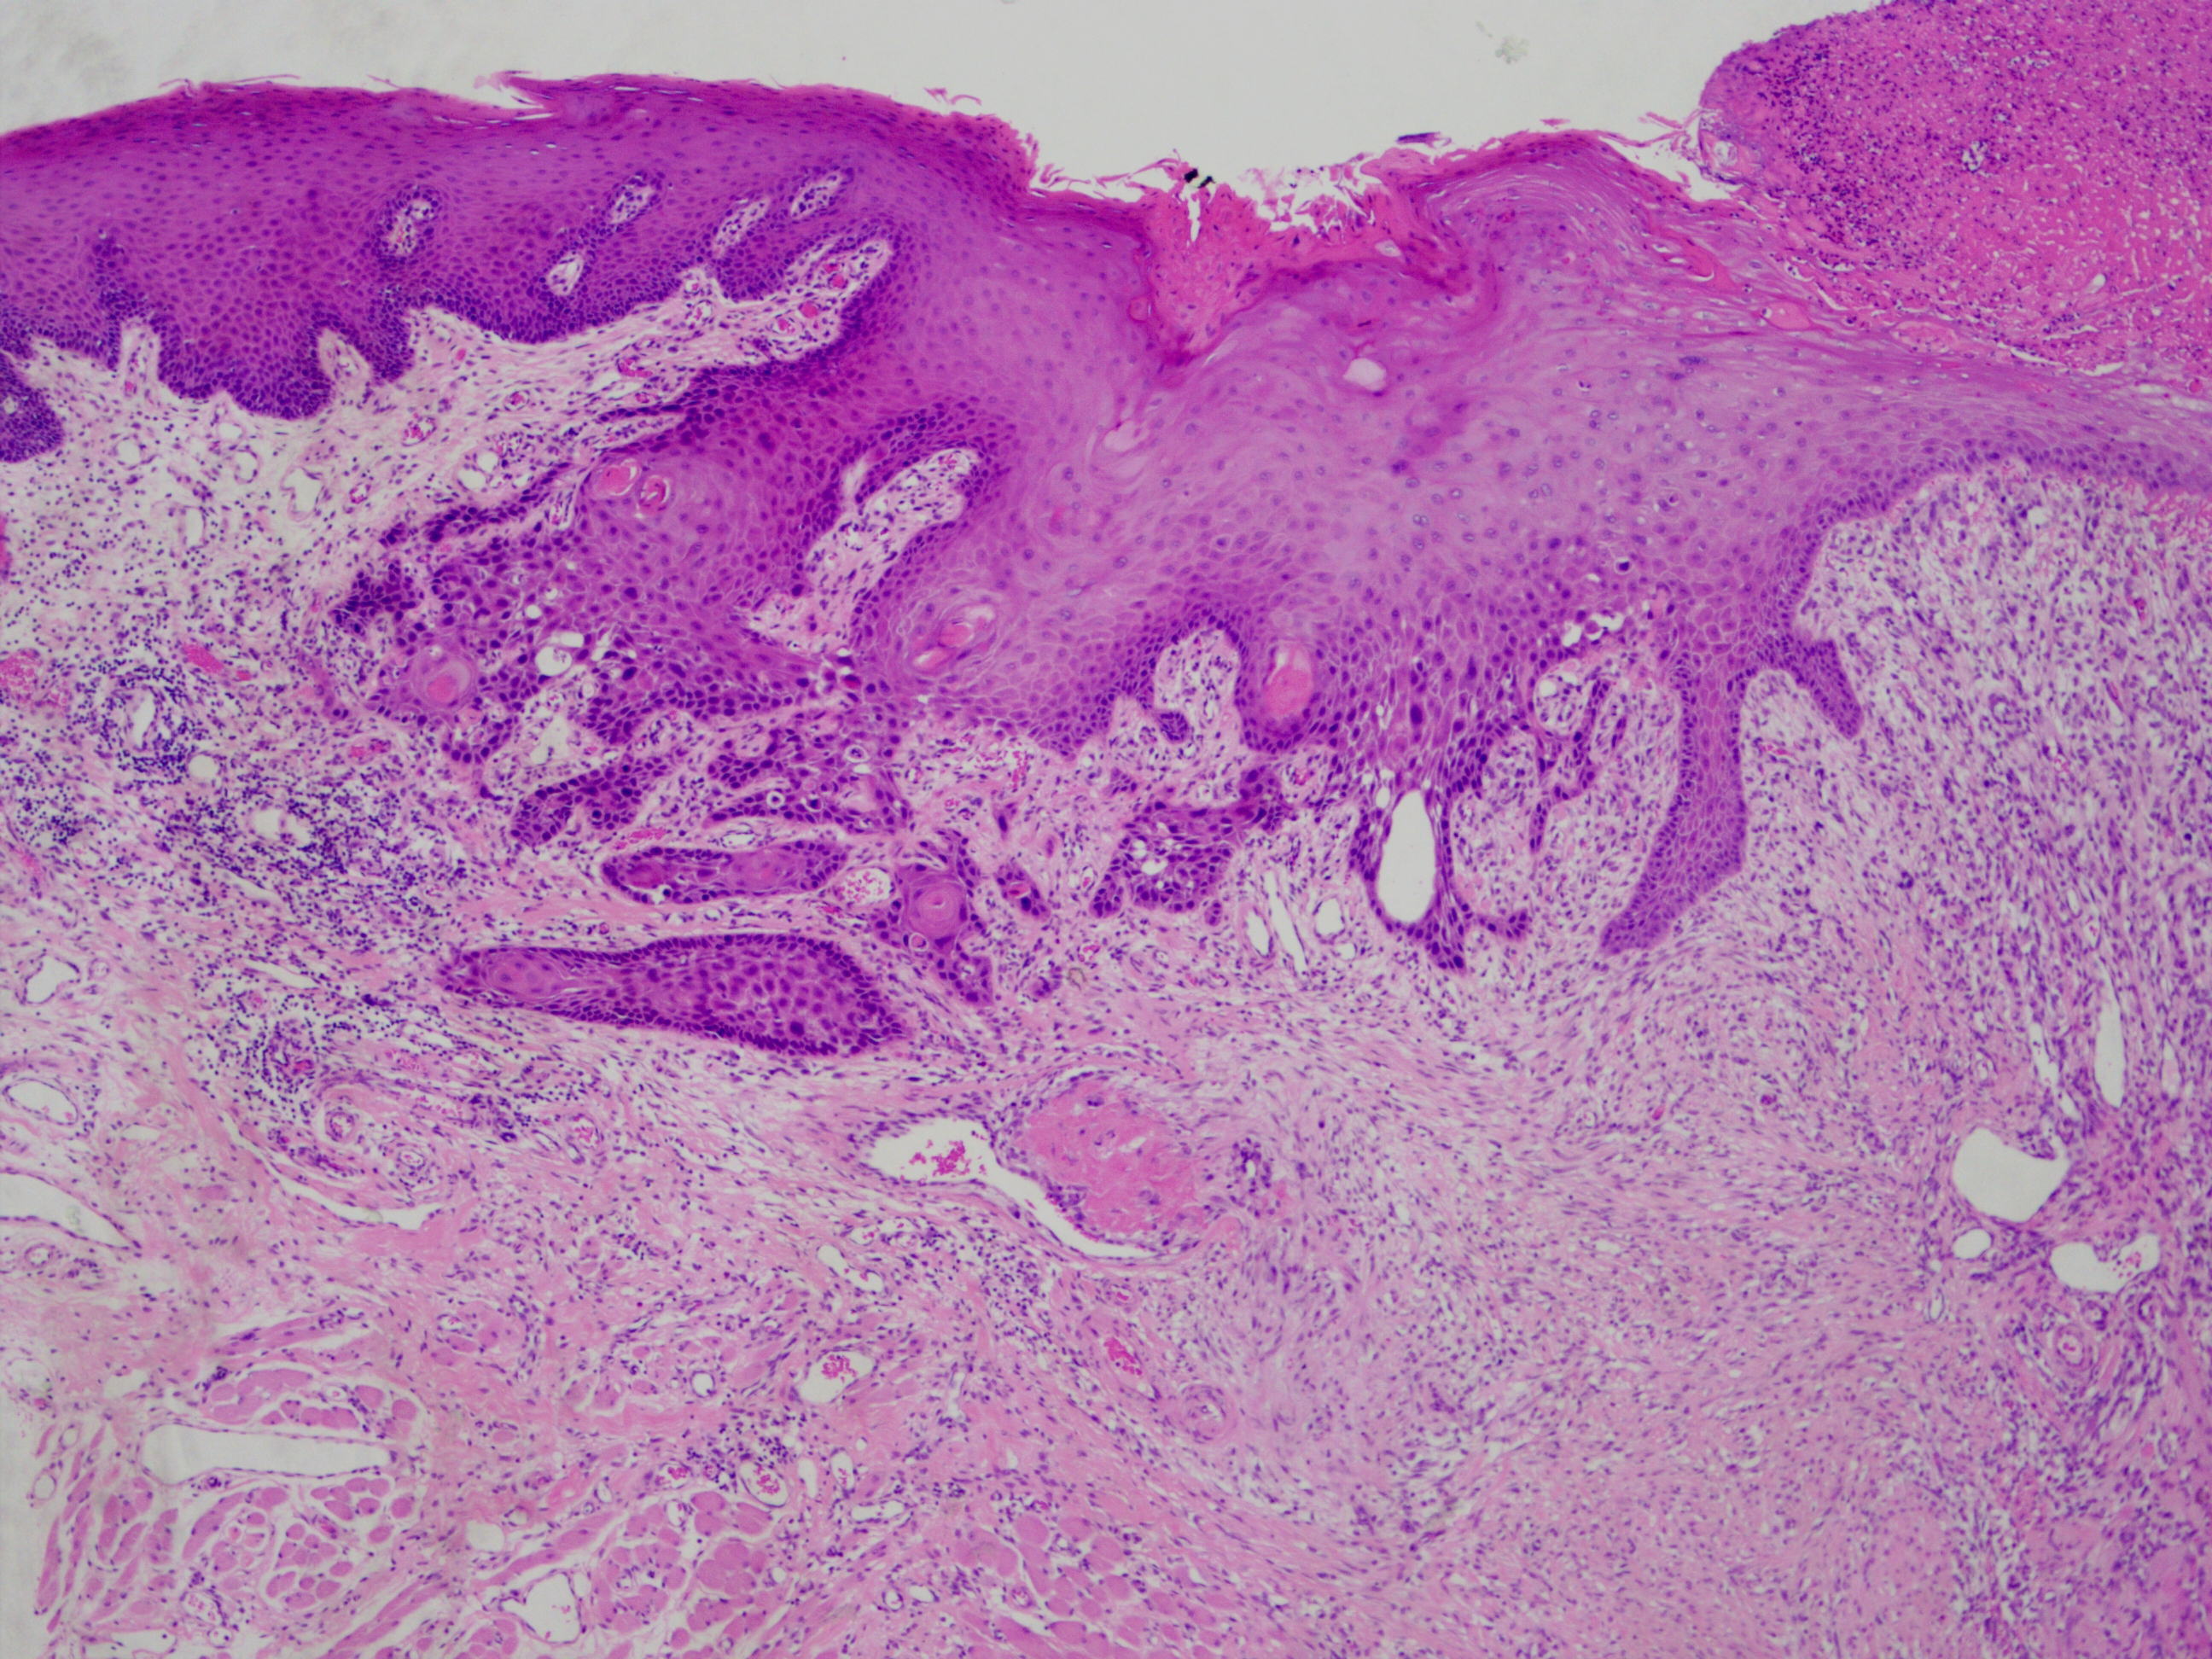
View 1: original magnification x40.
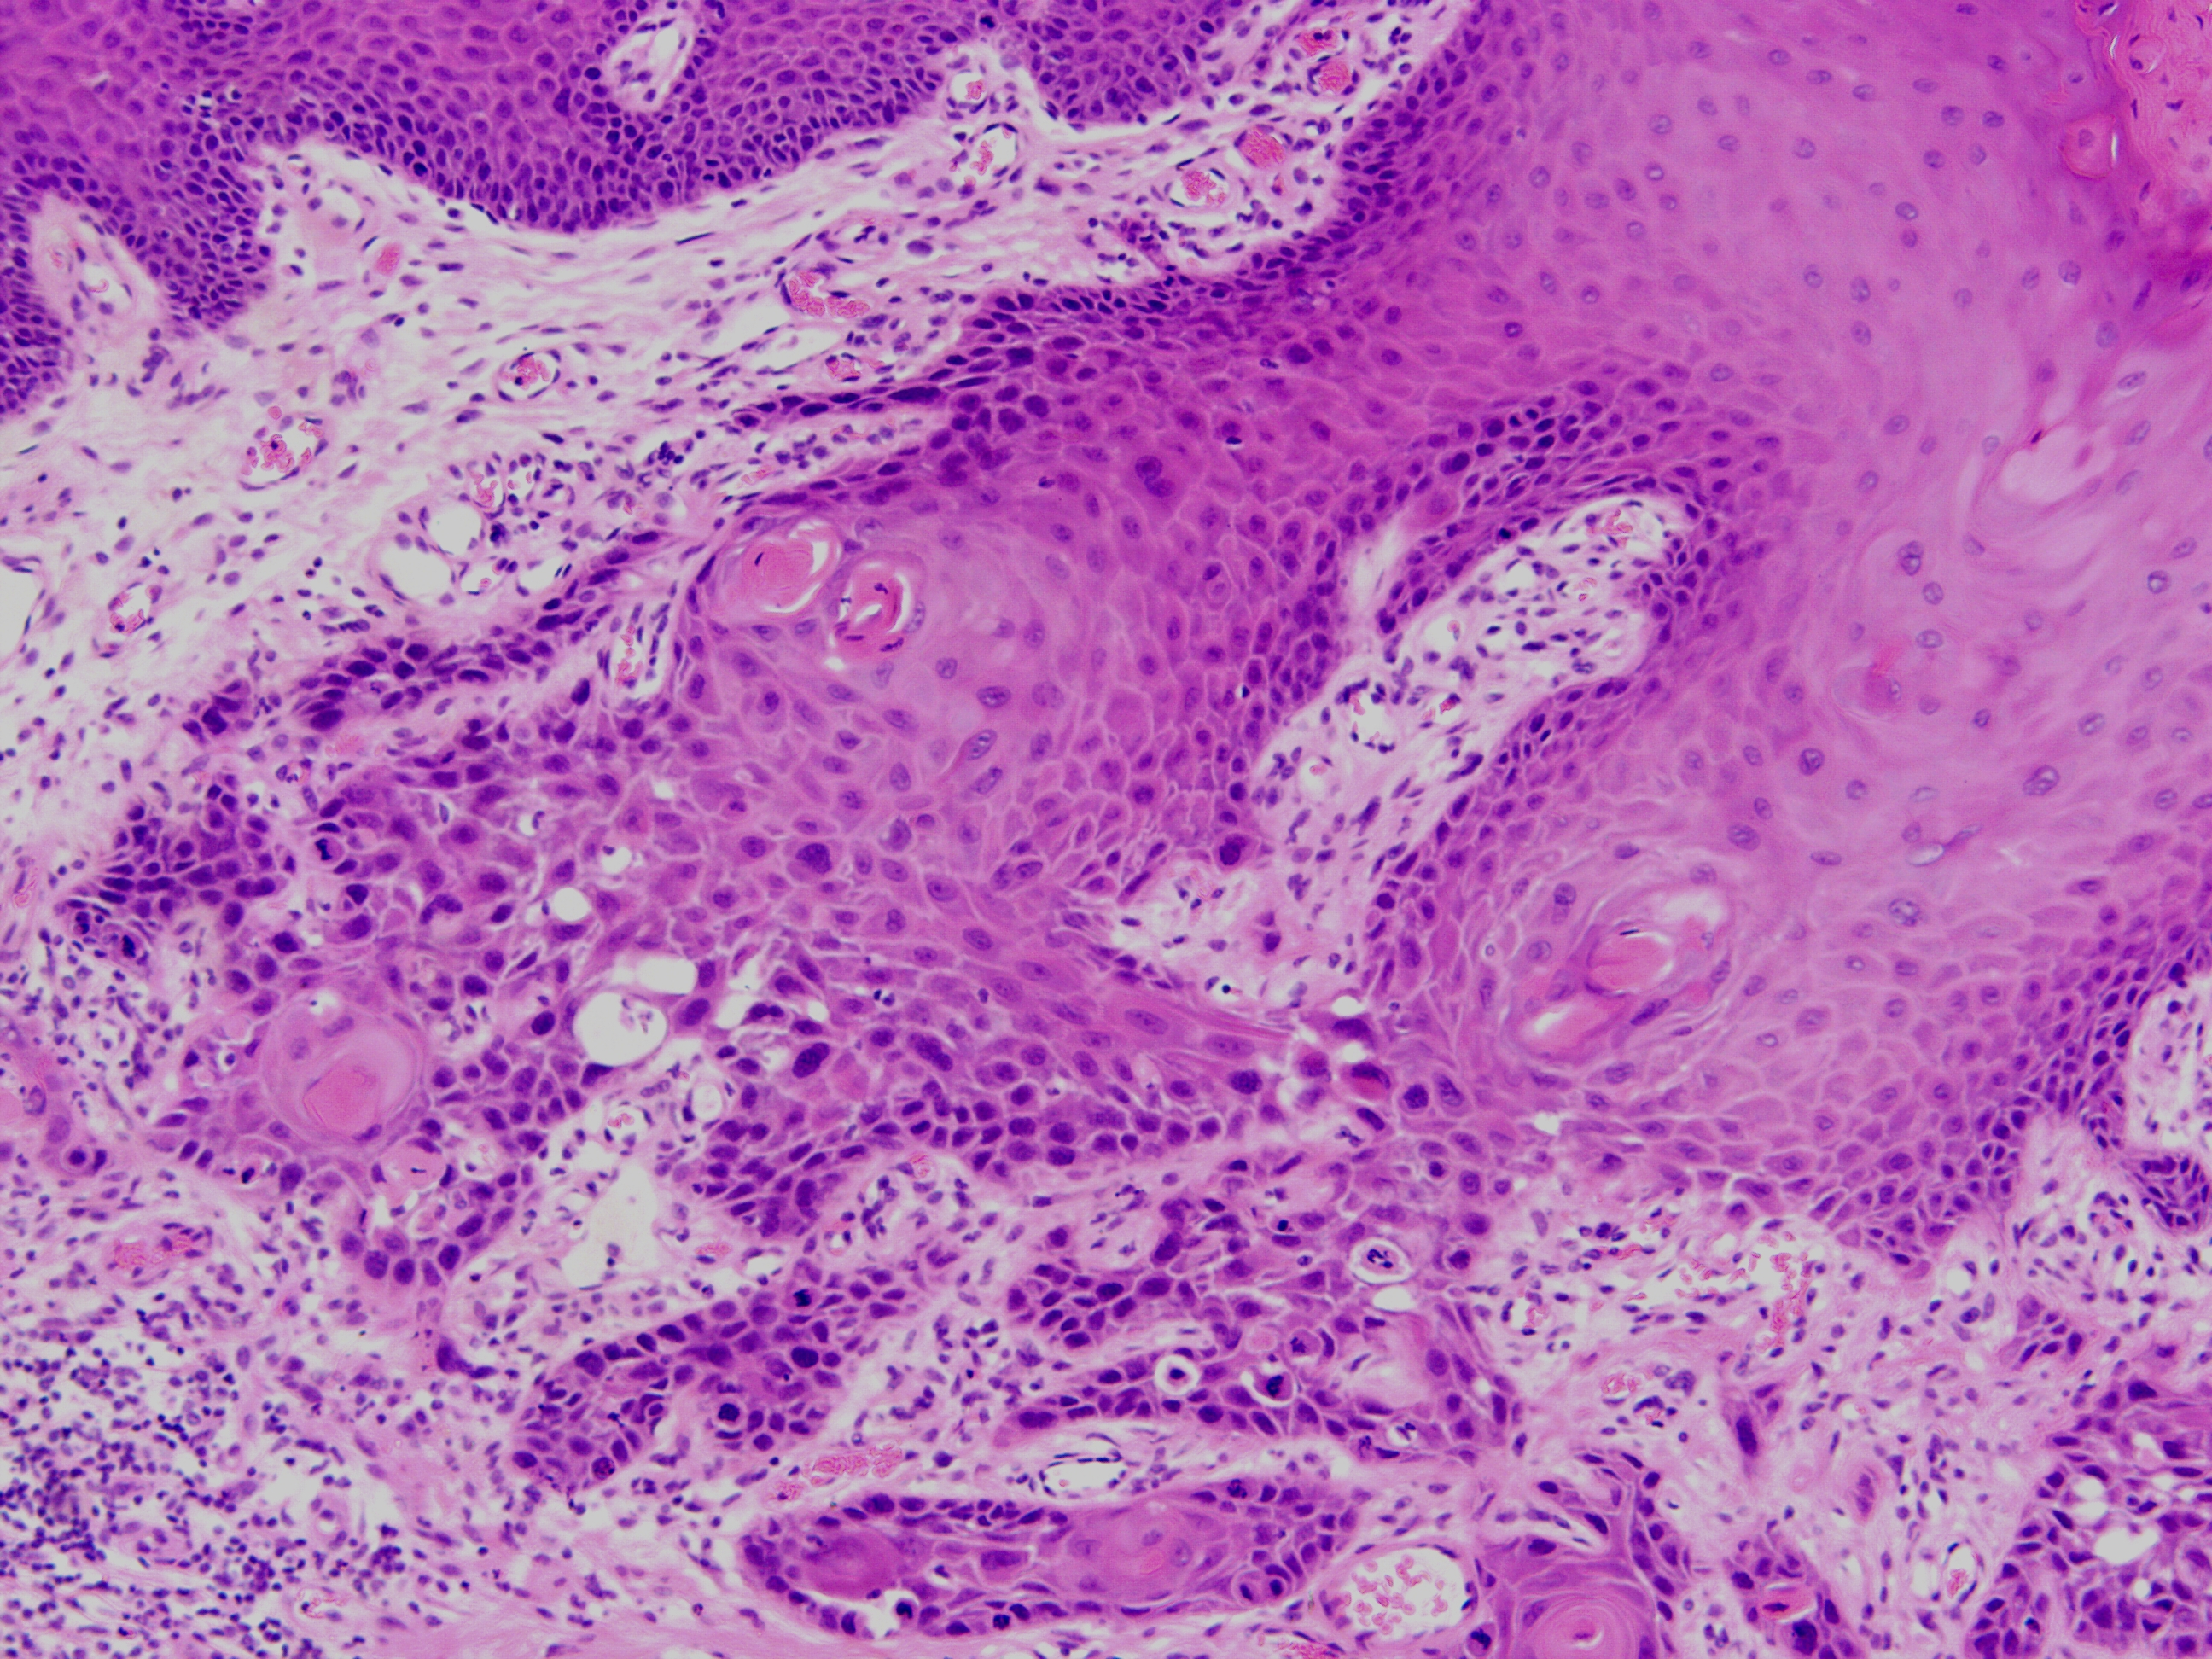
View 2: original magnification x100.
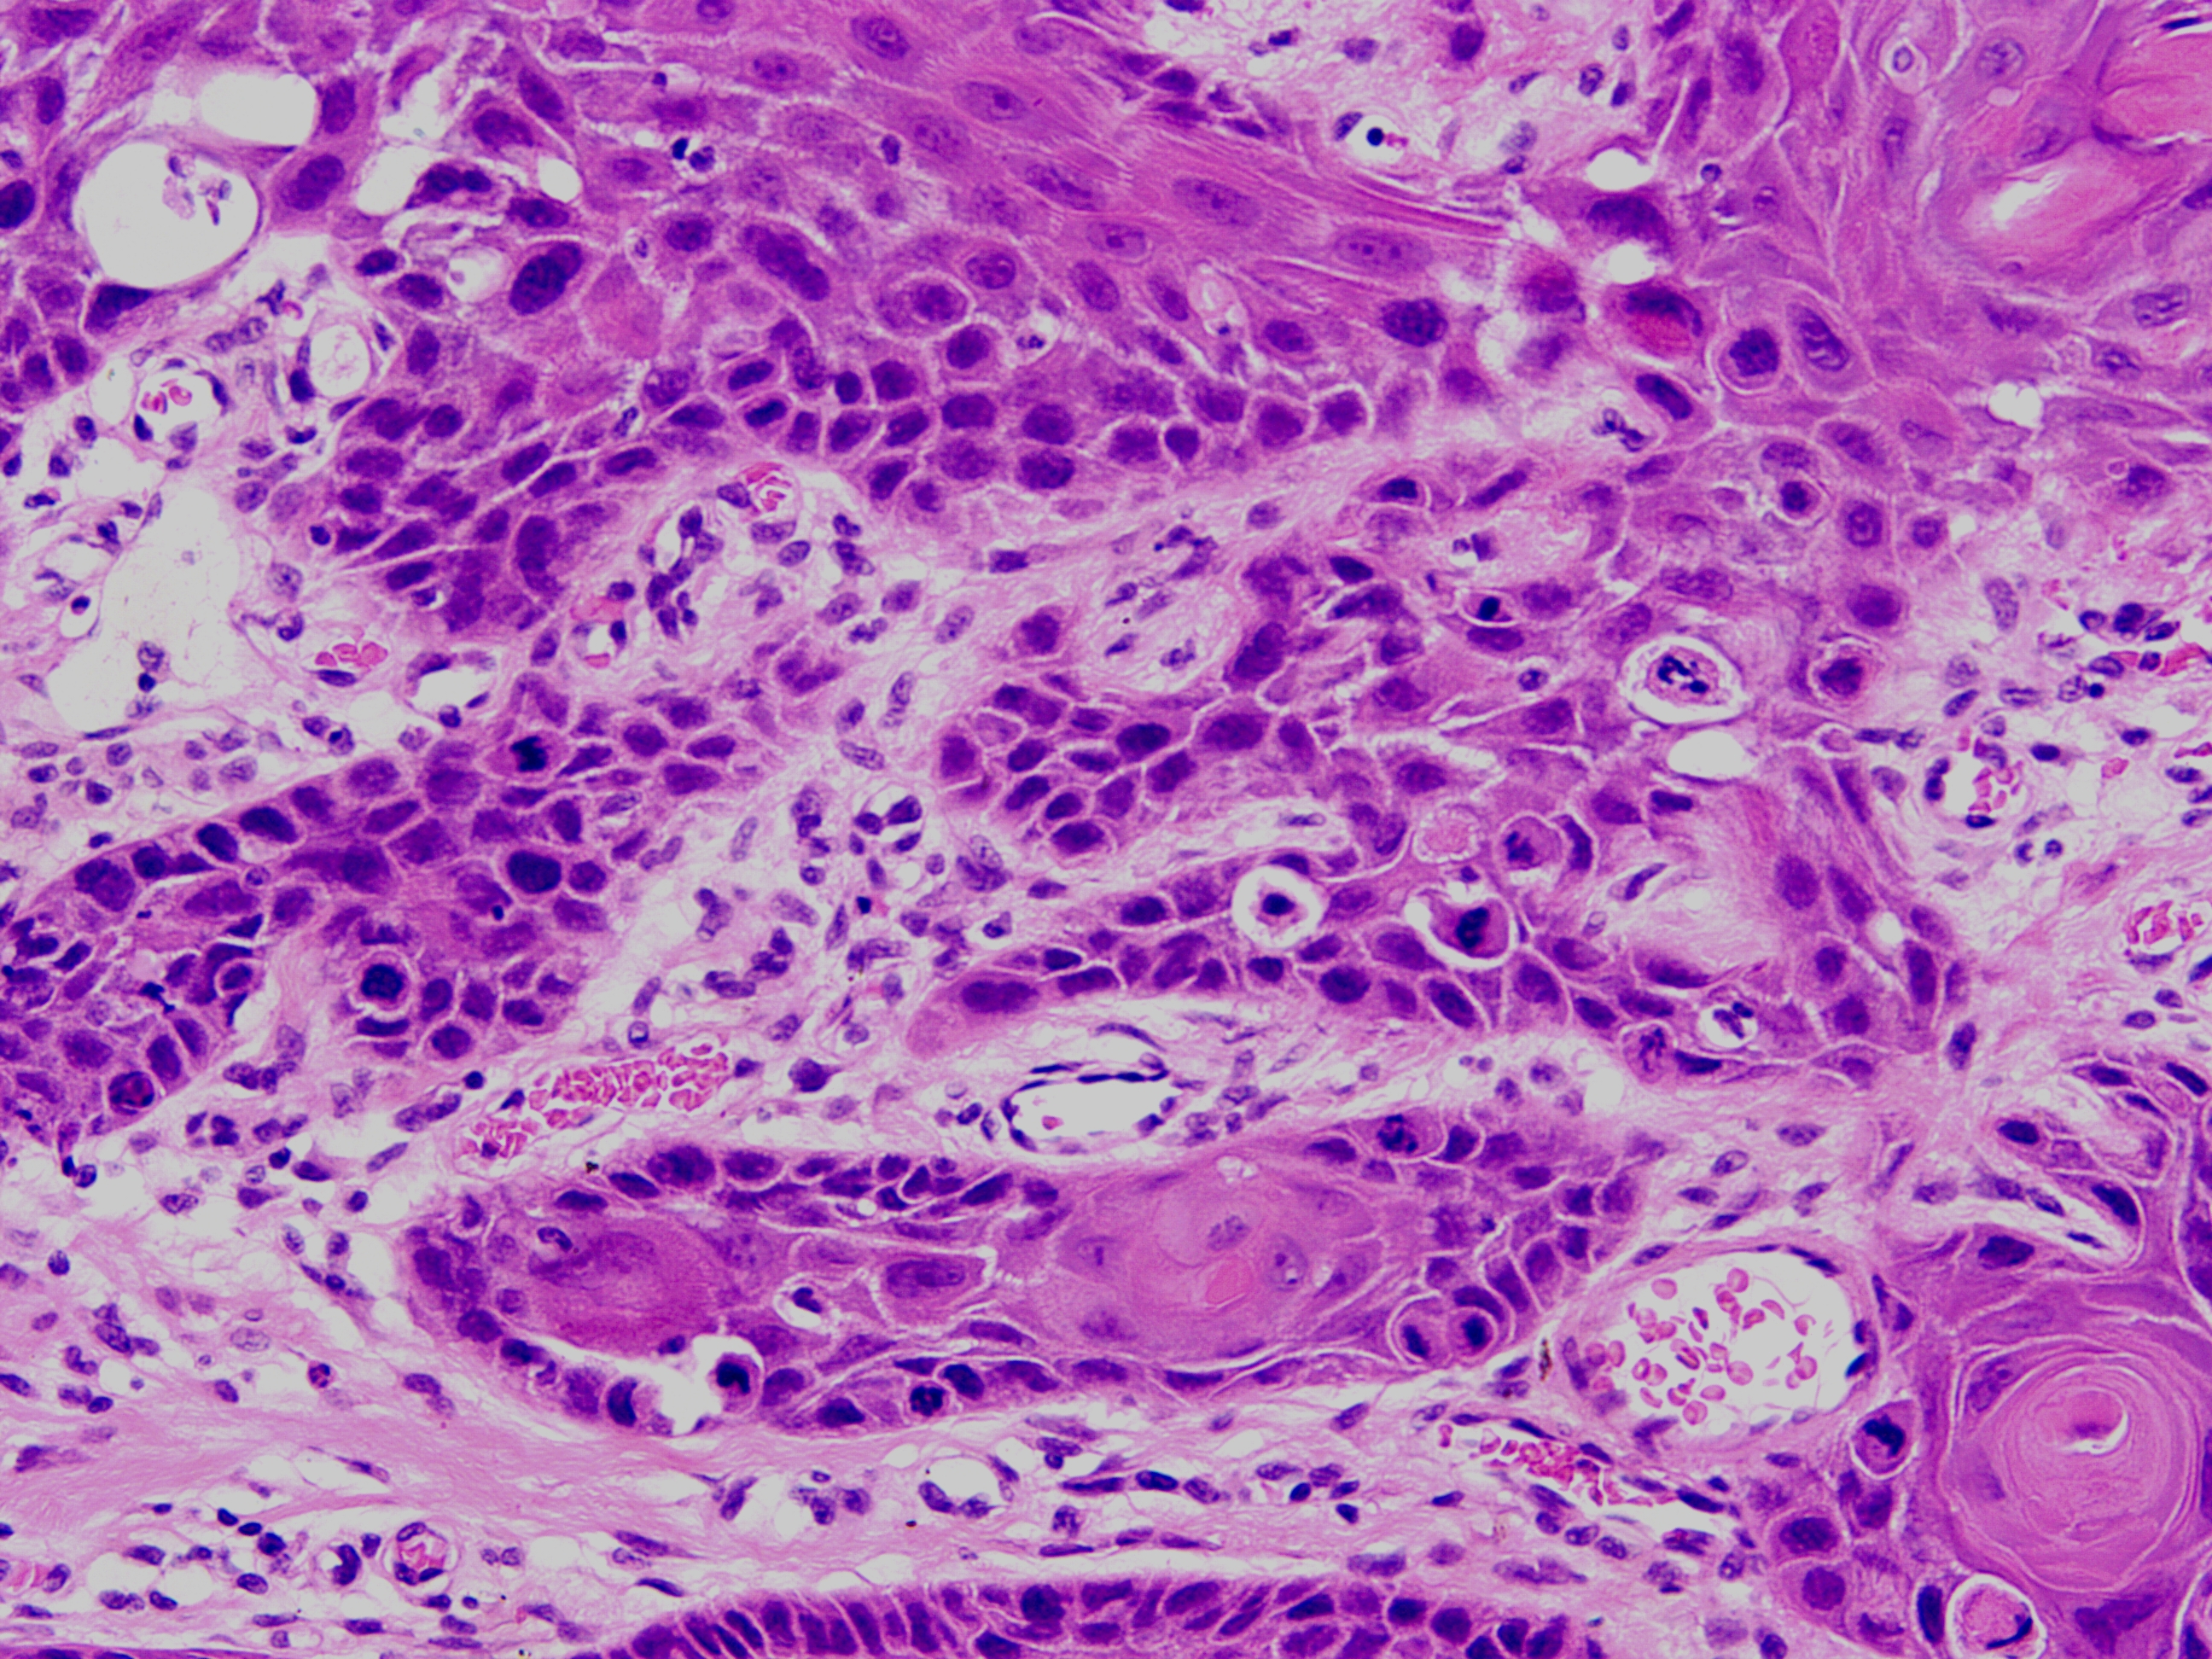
View 3: original magnification x200.
Paraffin section from the tongue, H&E: three views of one area from the lesion.
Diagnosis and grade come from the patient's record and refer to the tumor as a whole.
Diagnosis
Squamous cell carcinoma (SCC), well differentiated.